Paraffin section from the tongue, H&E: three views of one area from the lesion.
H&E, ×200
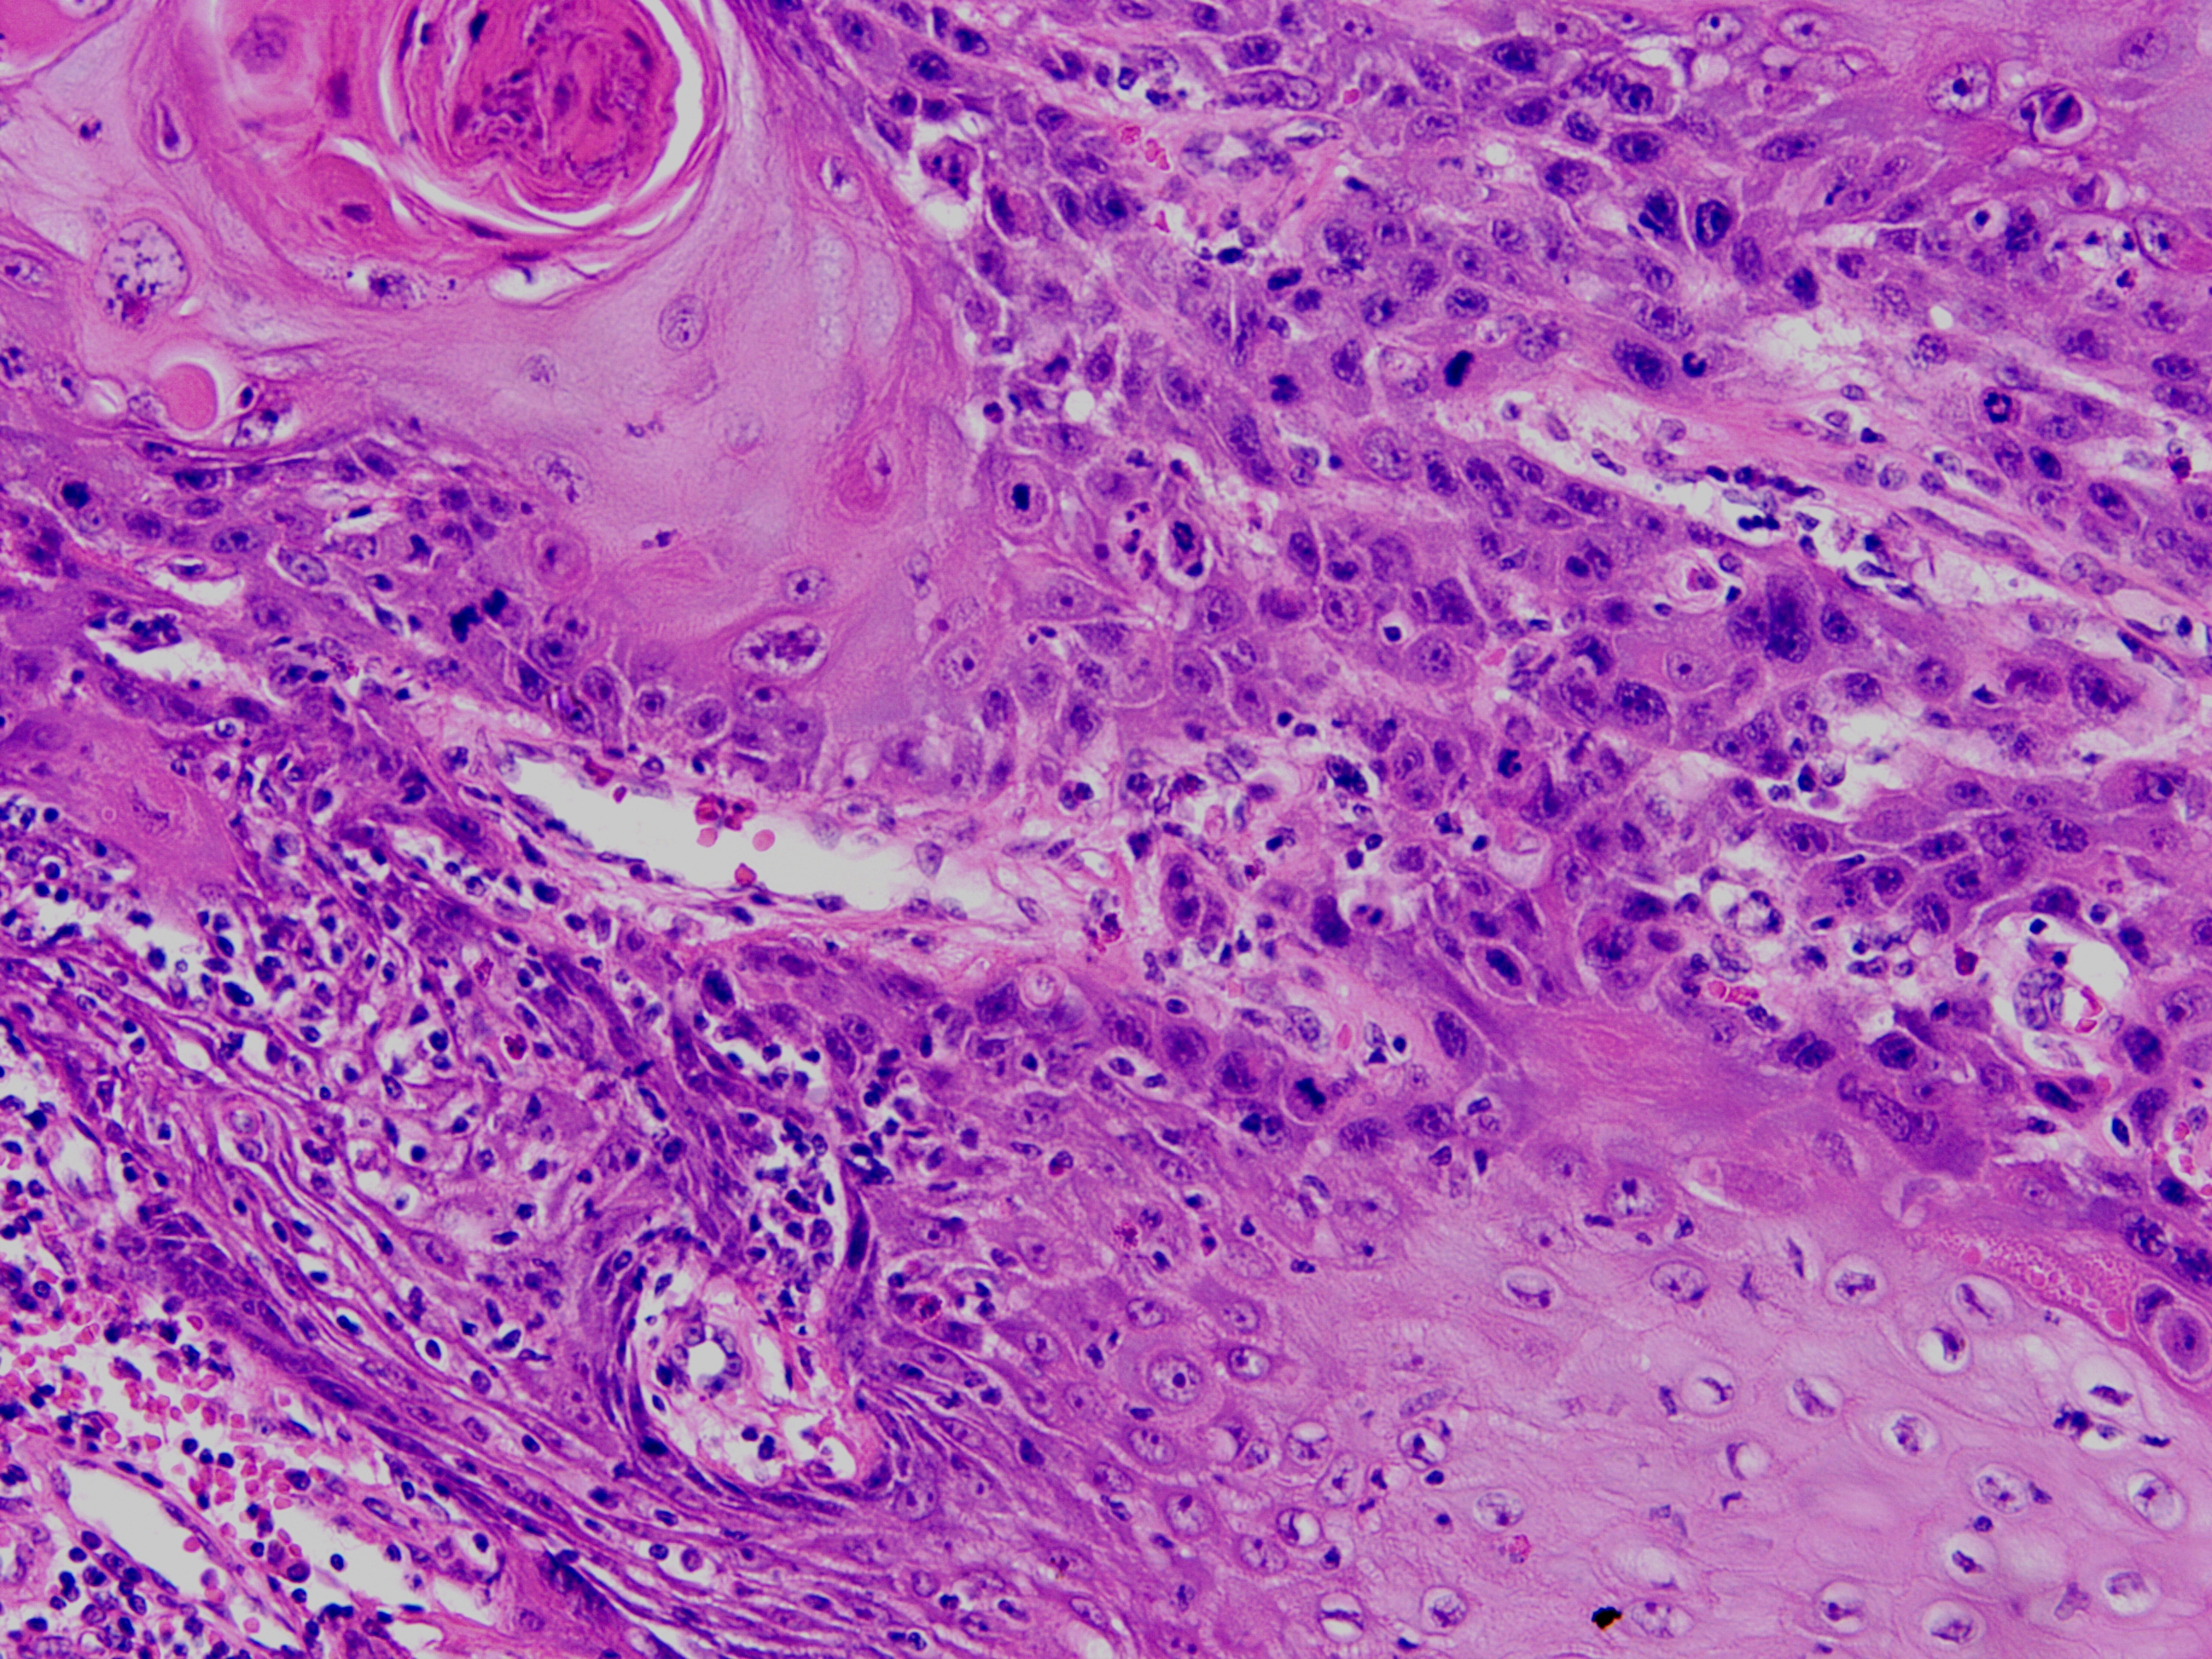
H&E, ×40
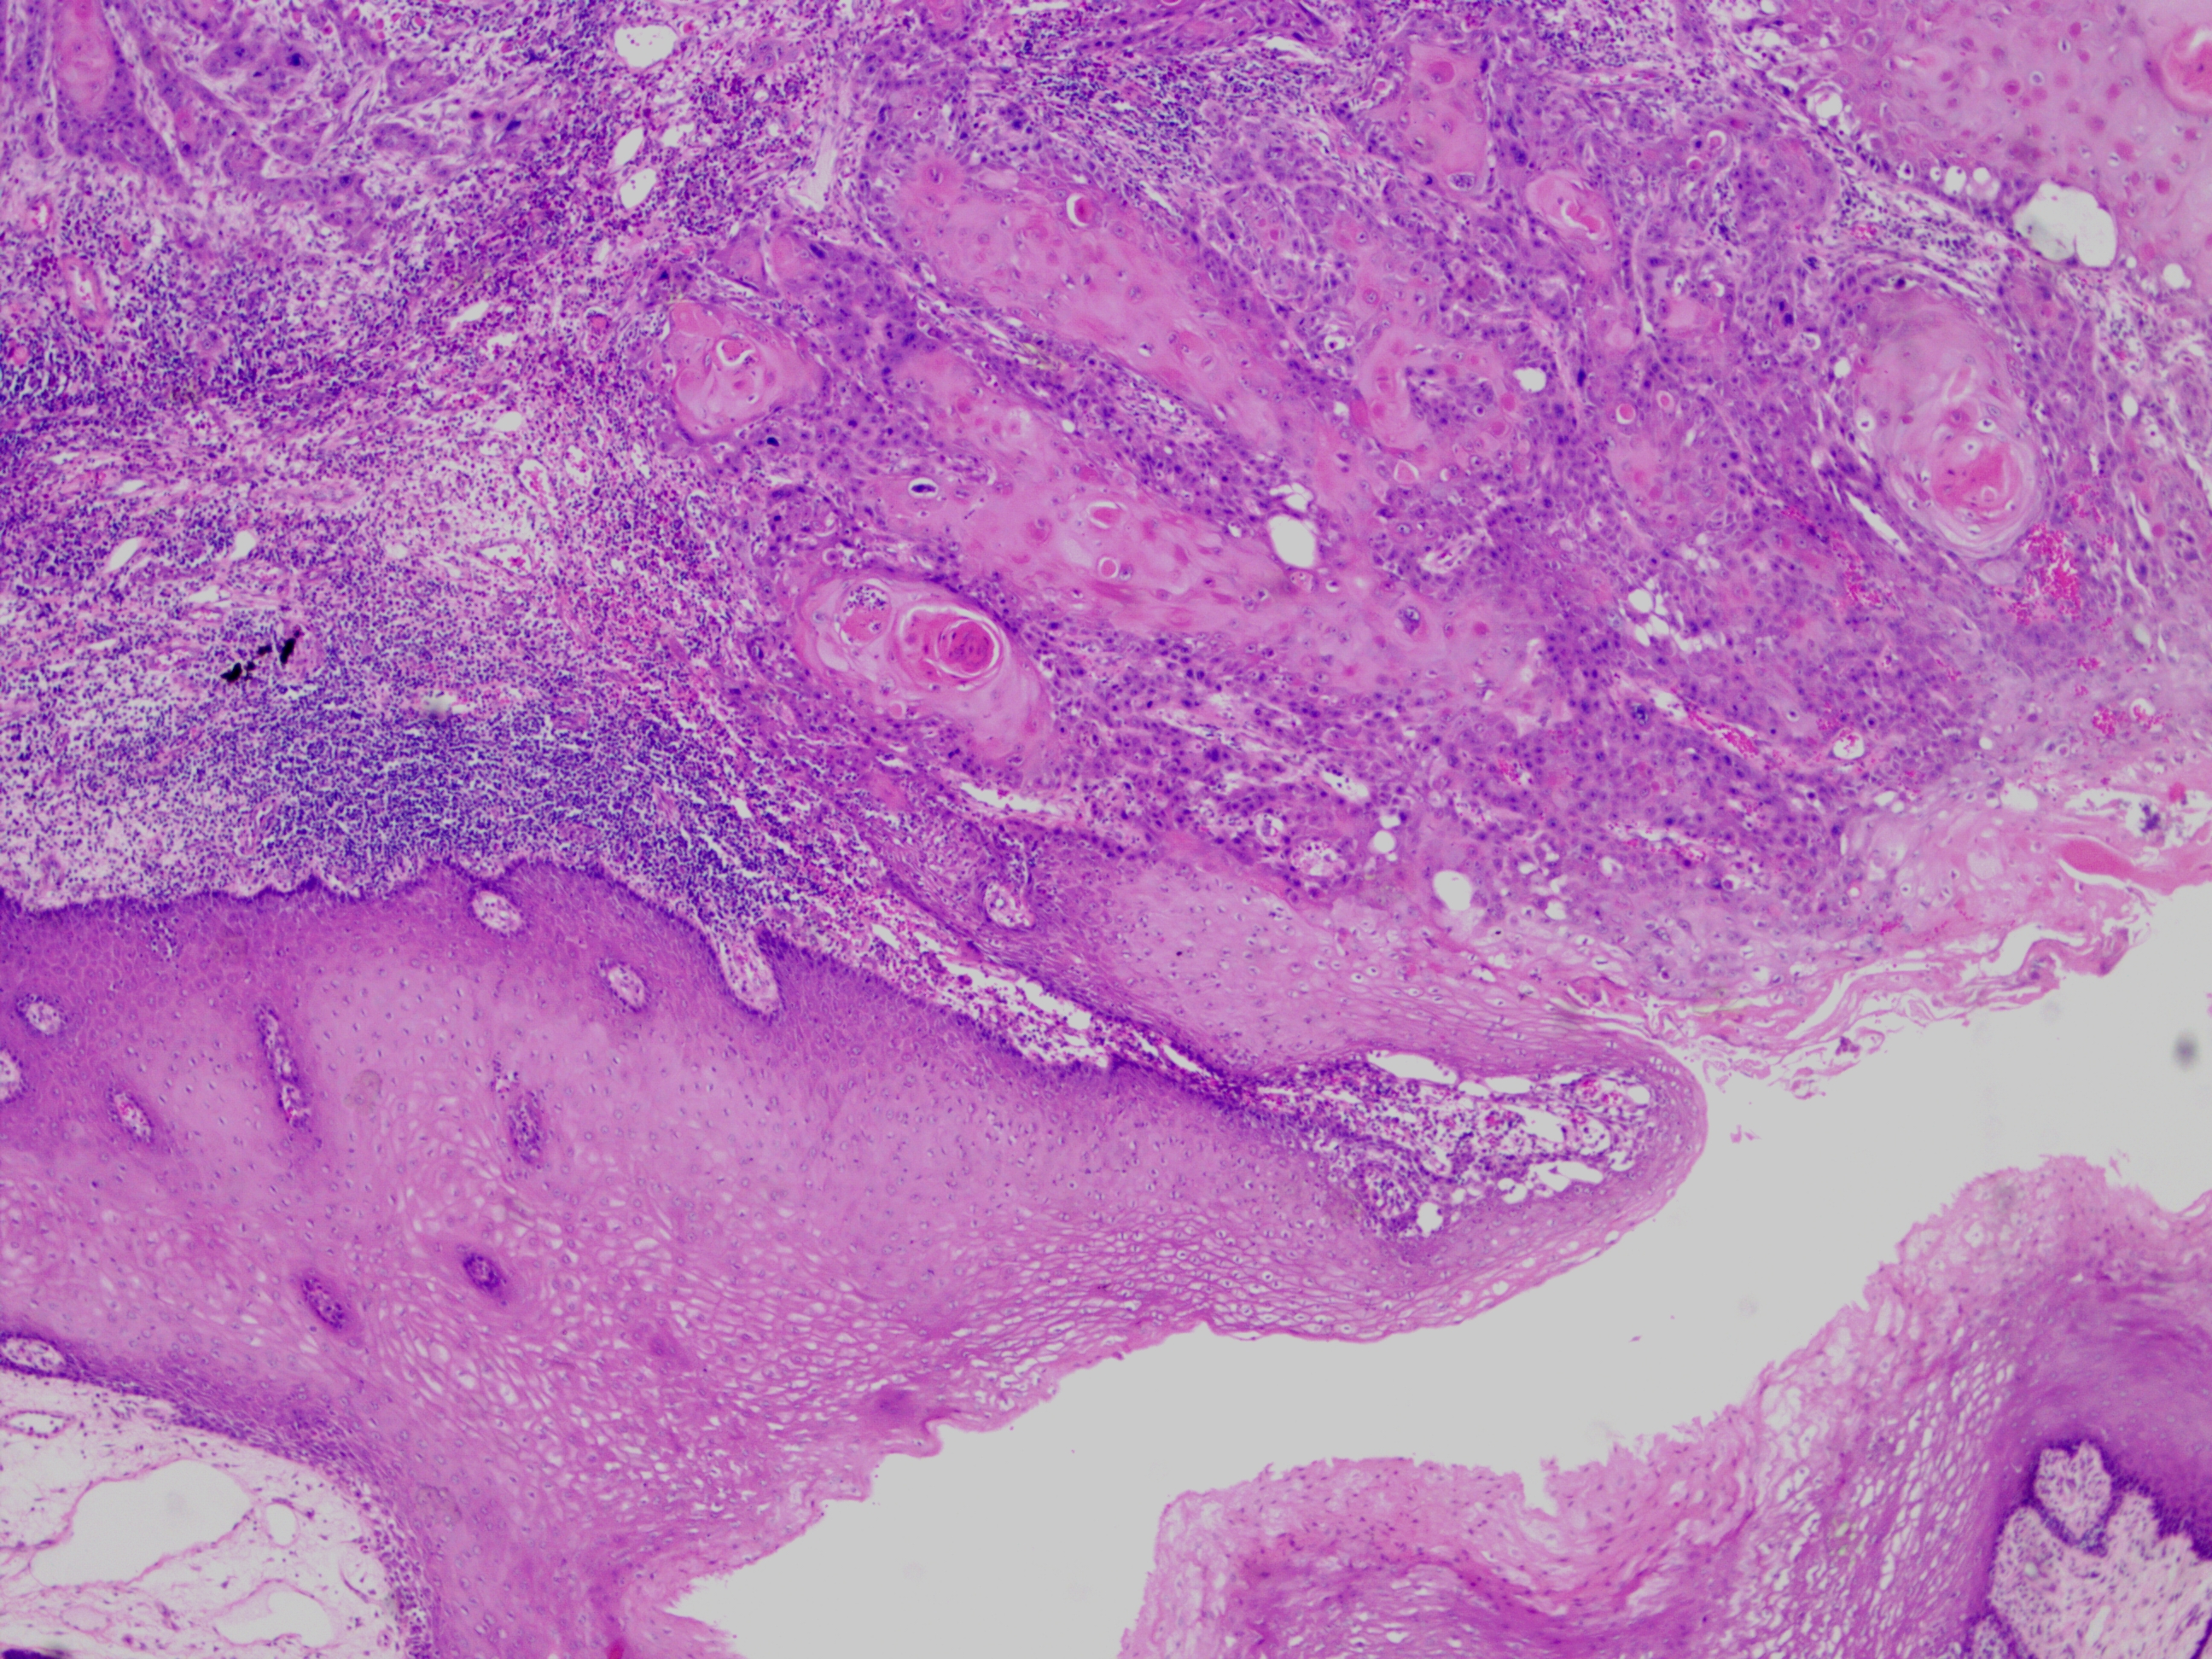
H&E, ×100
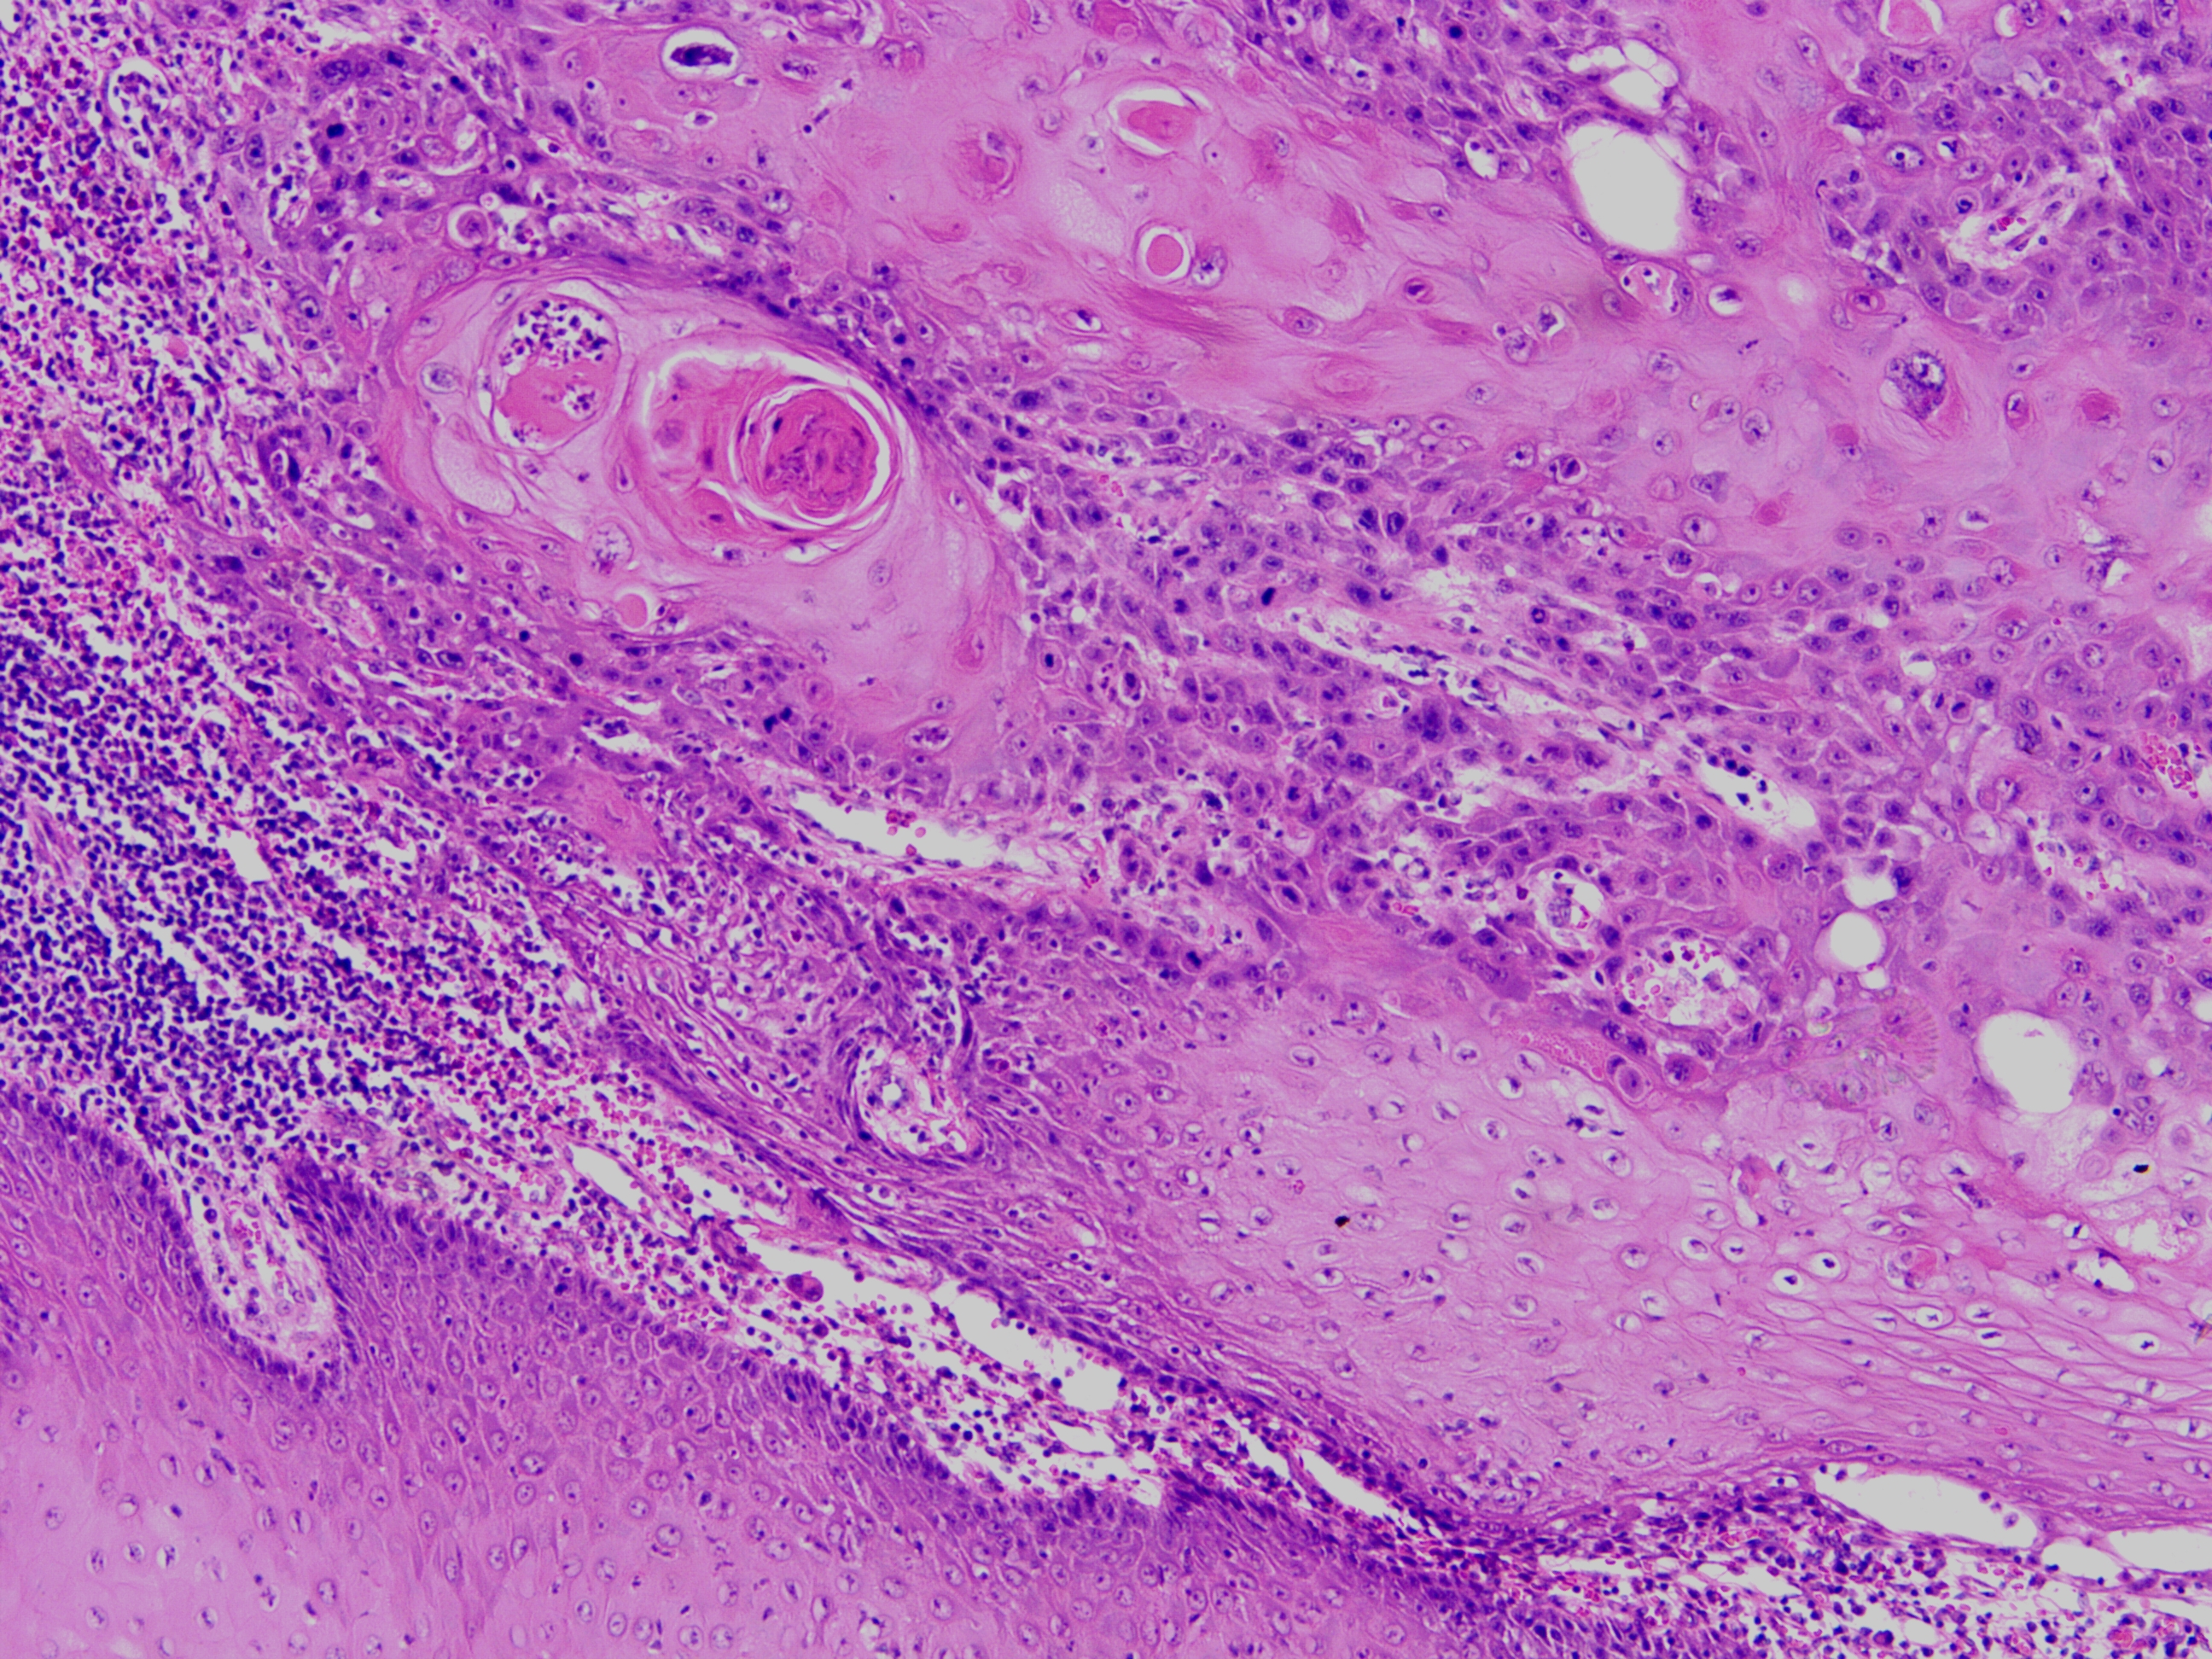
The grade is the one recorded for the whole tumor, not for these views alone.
The tumor was diagnosed as oral squamous cell carcinoma, well differentiated.